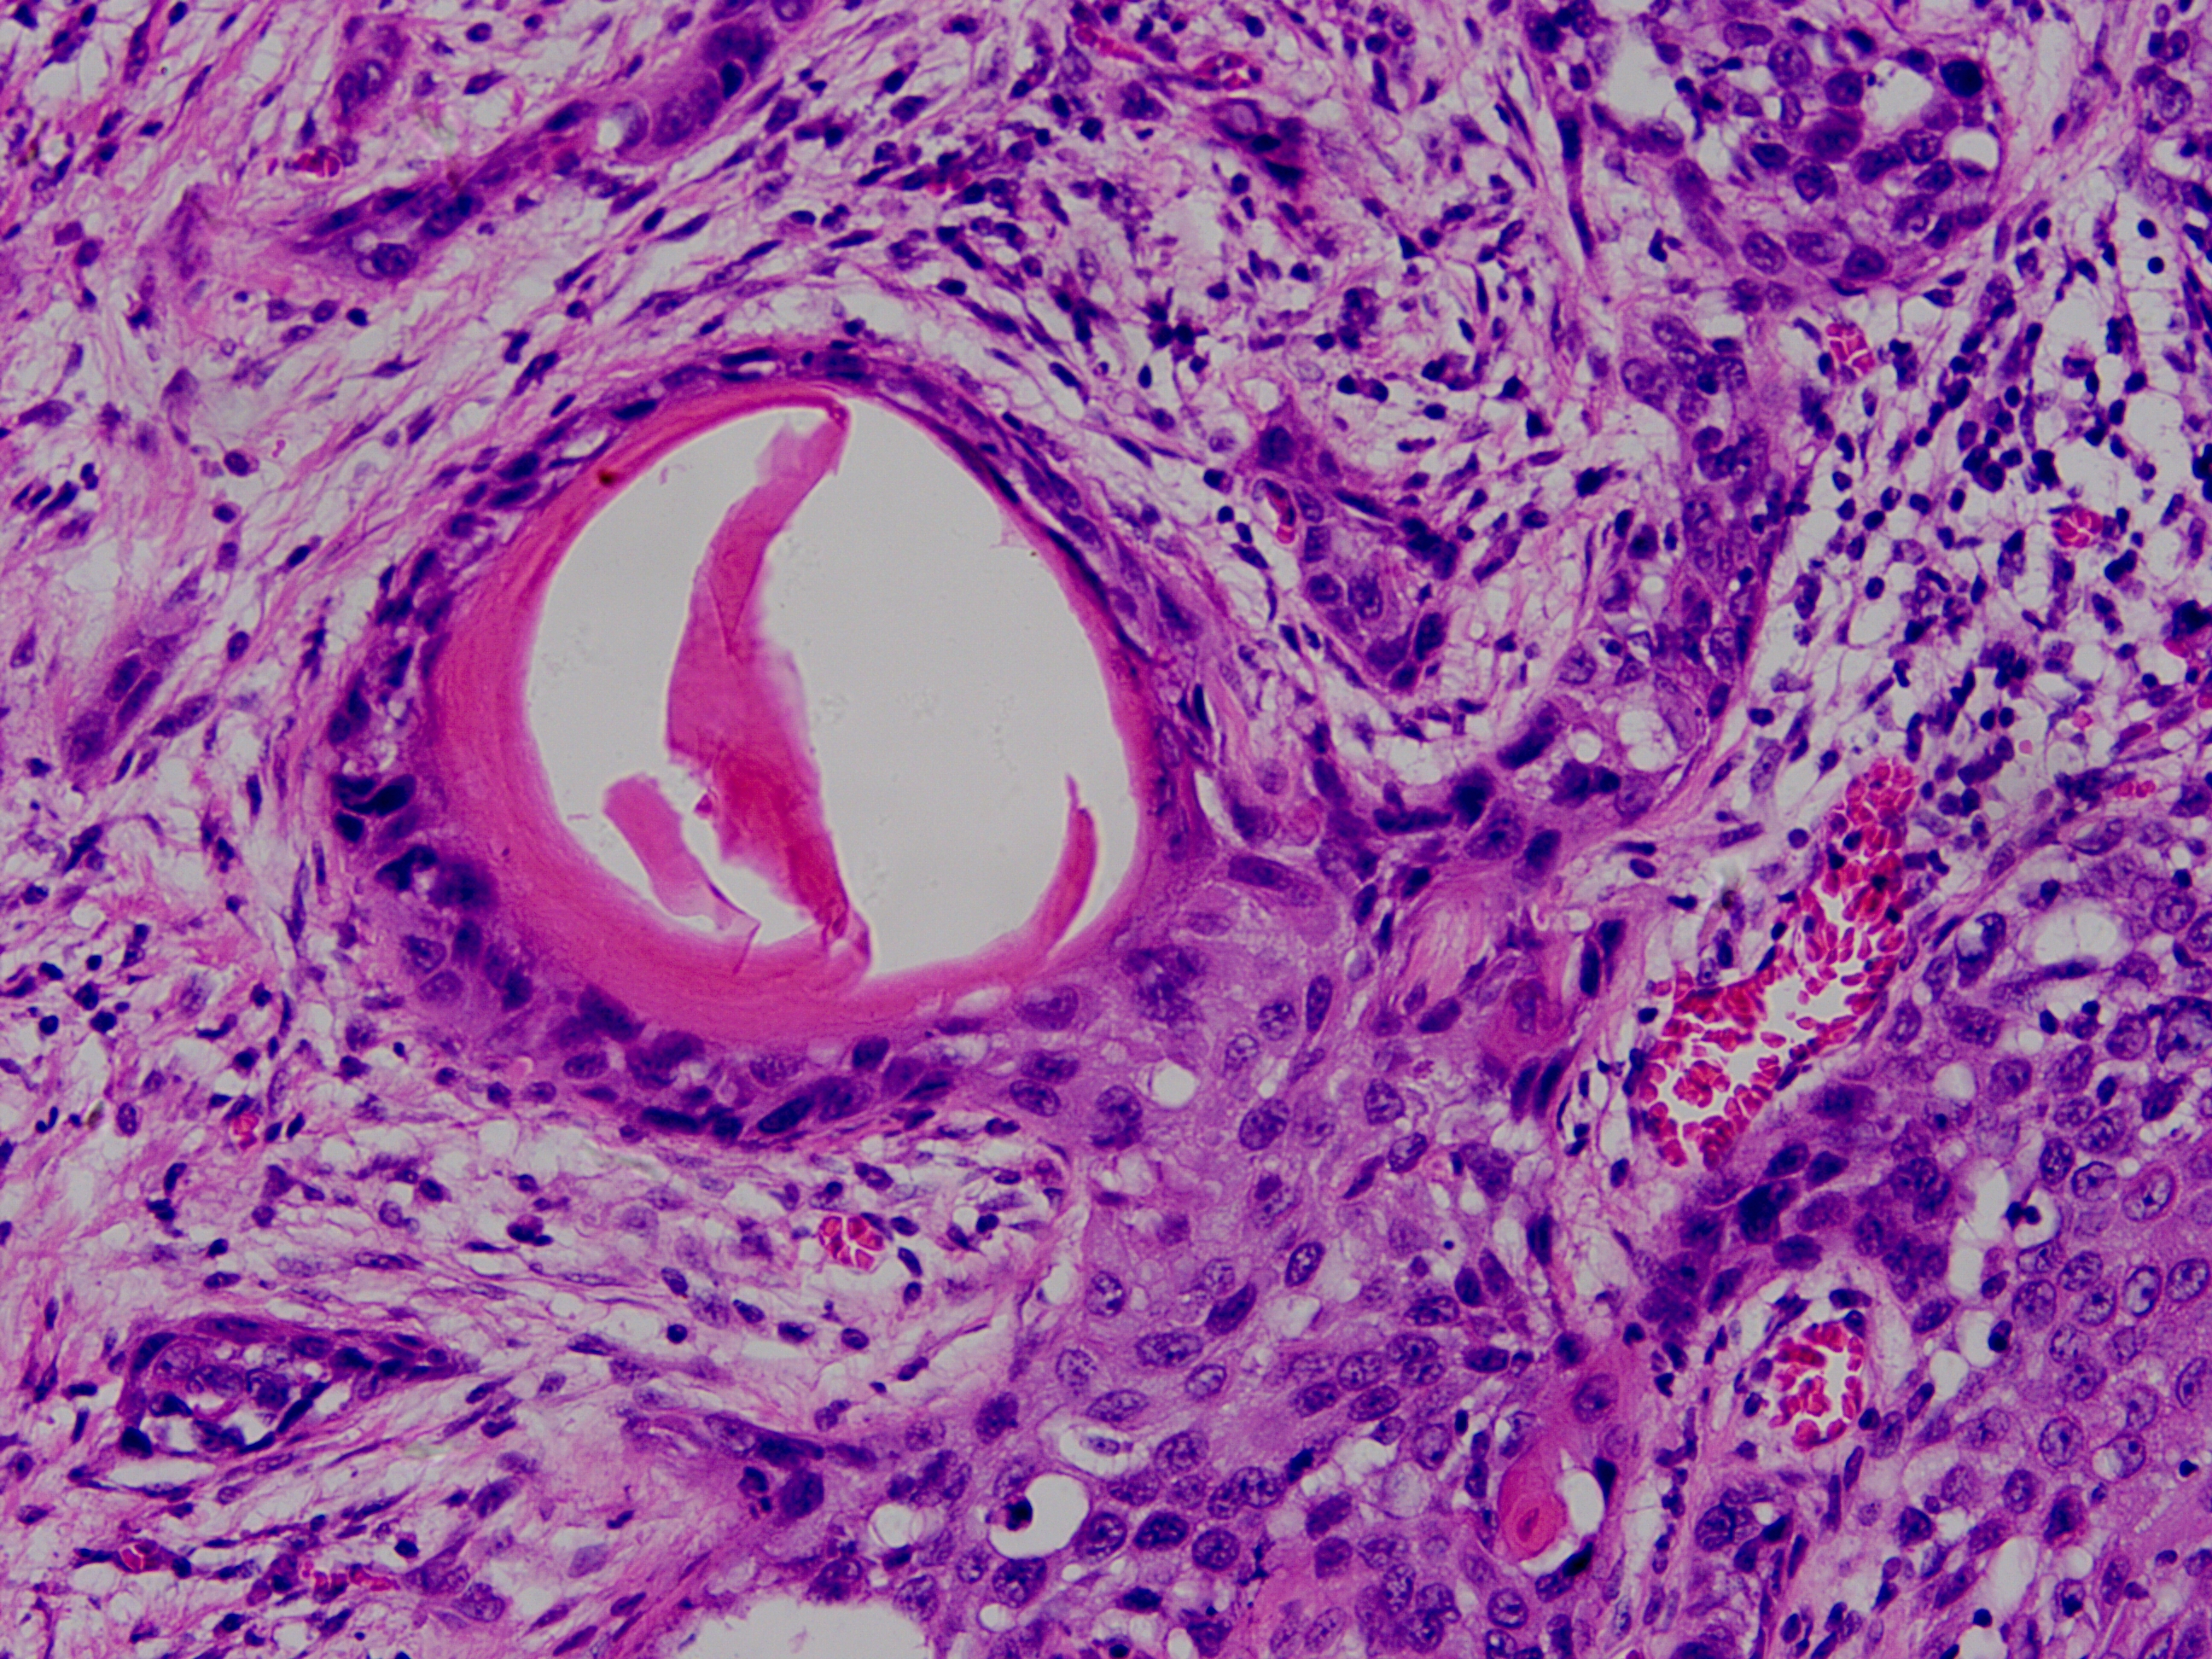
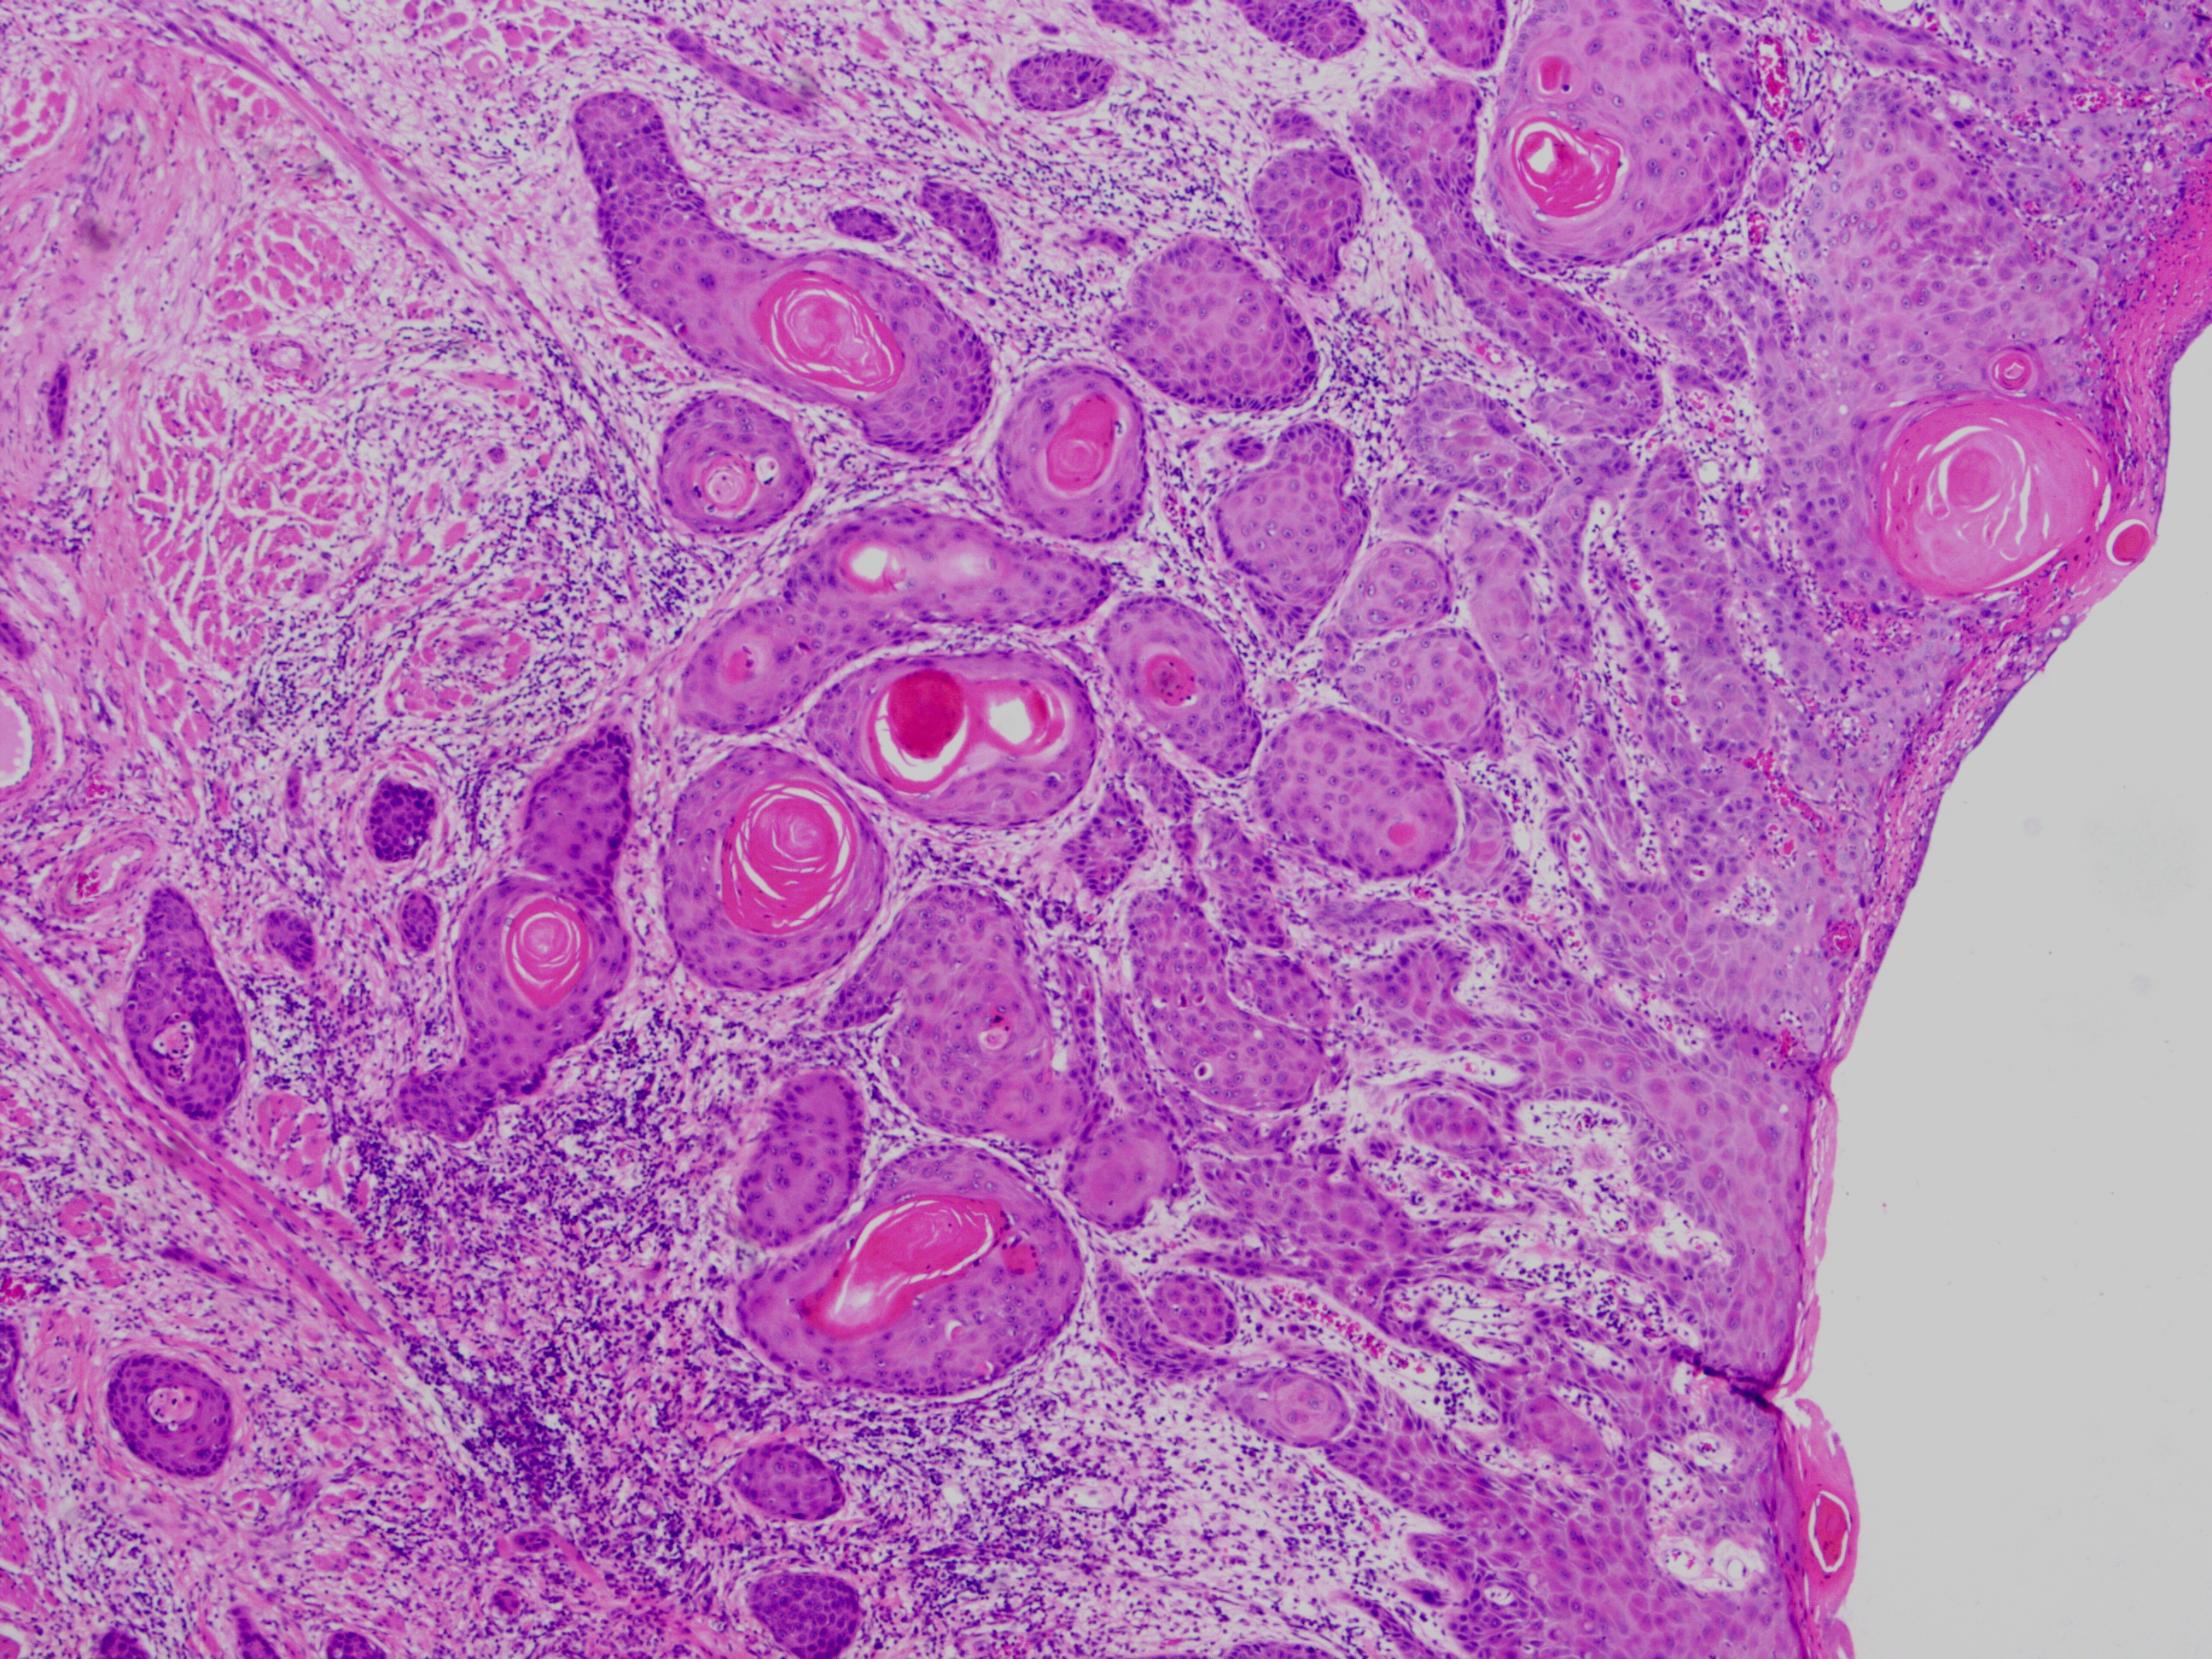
View 2: total magnification 40×.
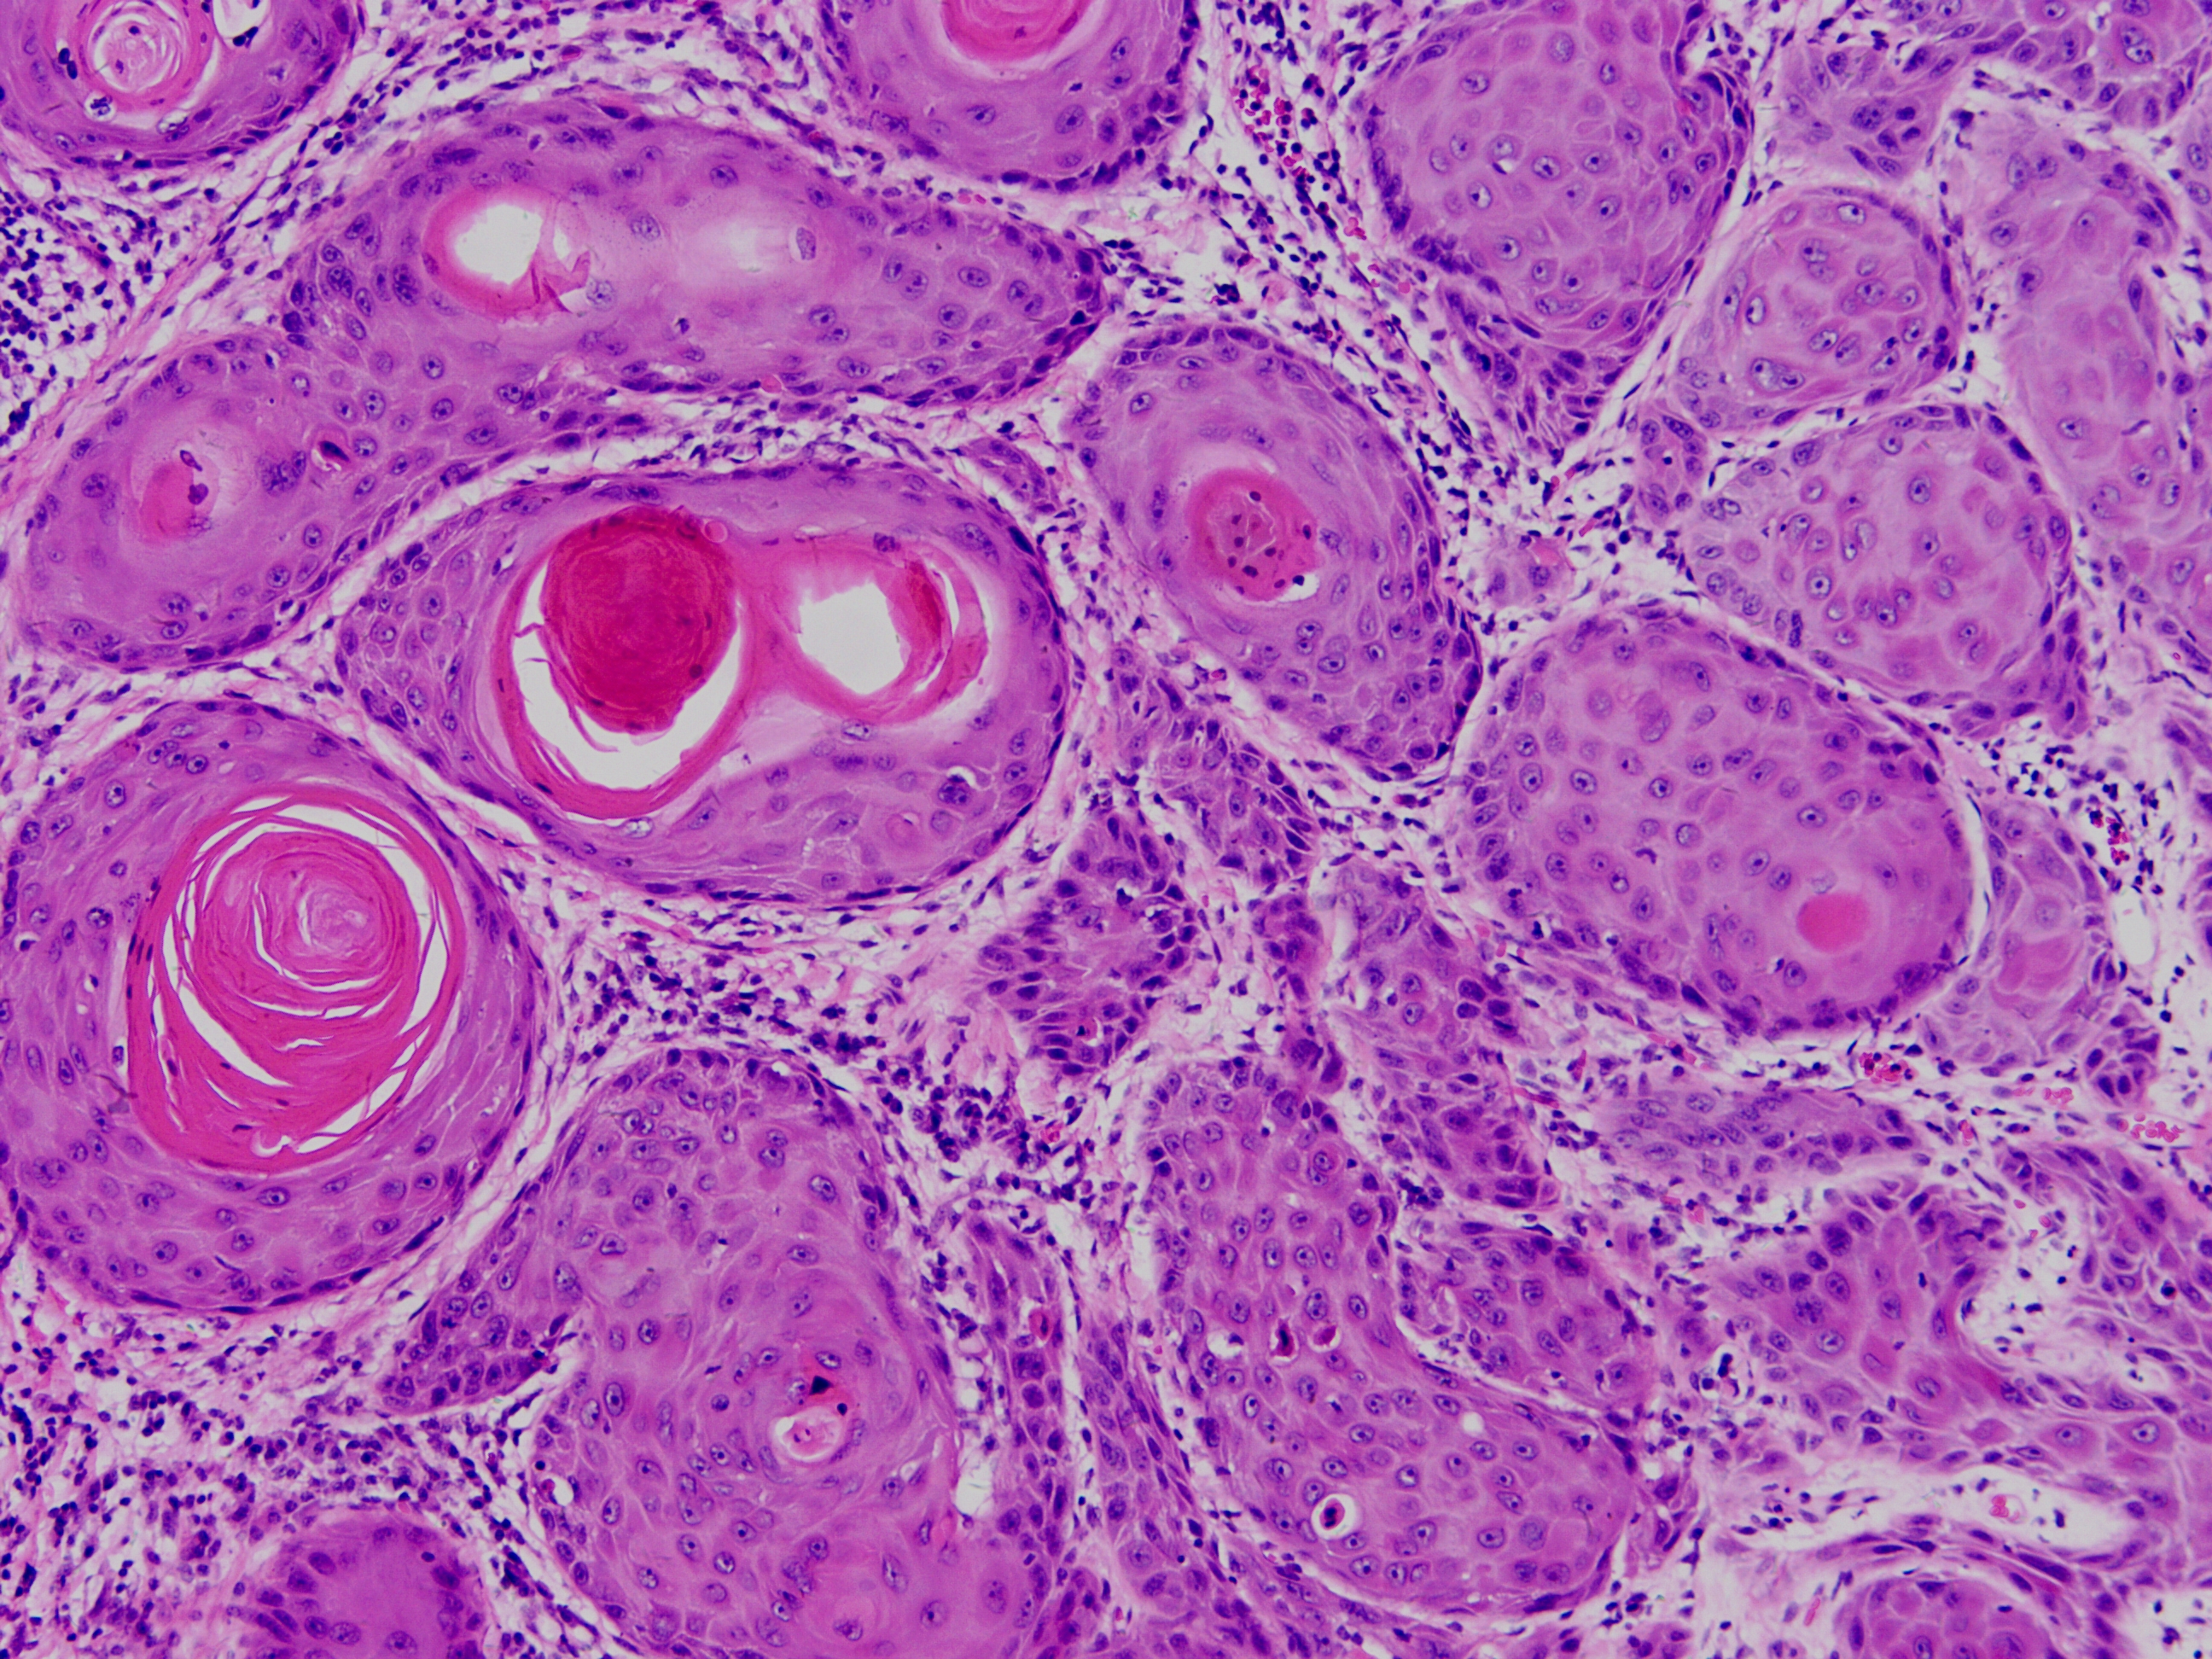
View 3: total magnification 100×.
H&E-stained tissue from a patient who had surgery for a lesion of the tongue. The photos show the center of the lesion.
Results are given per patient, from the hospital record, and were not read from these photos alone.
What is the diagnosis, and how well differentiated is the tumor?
Squamous cell carcinoma (SCC), moderately differentiated.
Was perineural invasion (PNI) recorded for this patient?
No, none was recorded.
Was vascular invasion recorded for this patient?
No, none was recorded.
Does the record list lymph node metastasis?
No, none was recorded.
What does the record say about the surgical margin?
Clear of tumor.